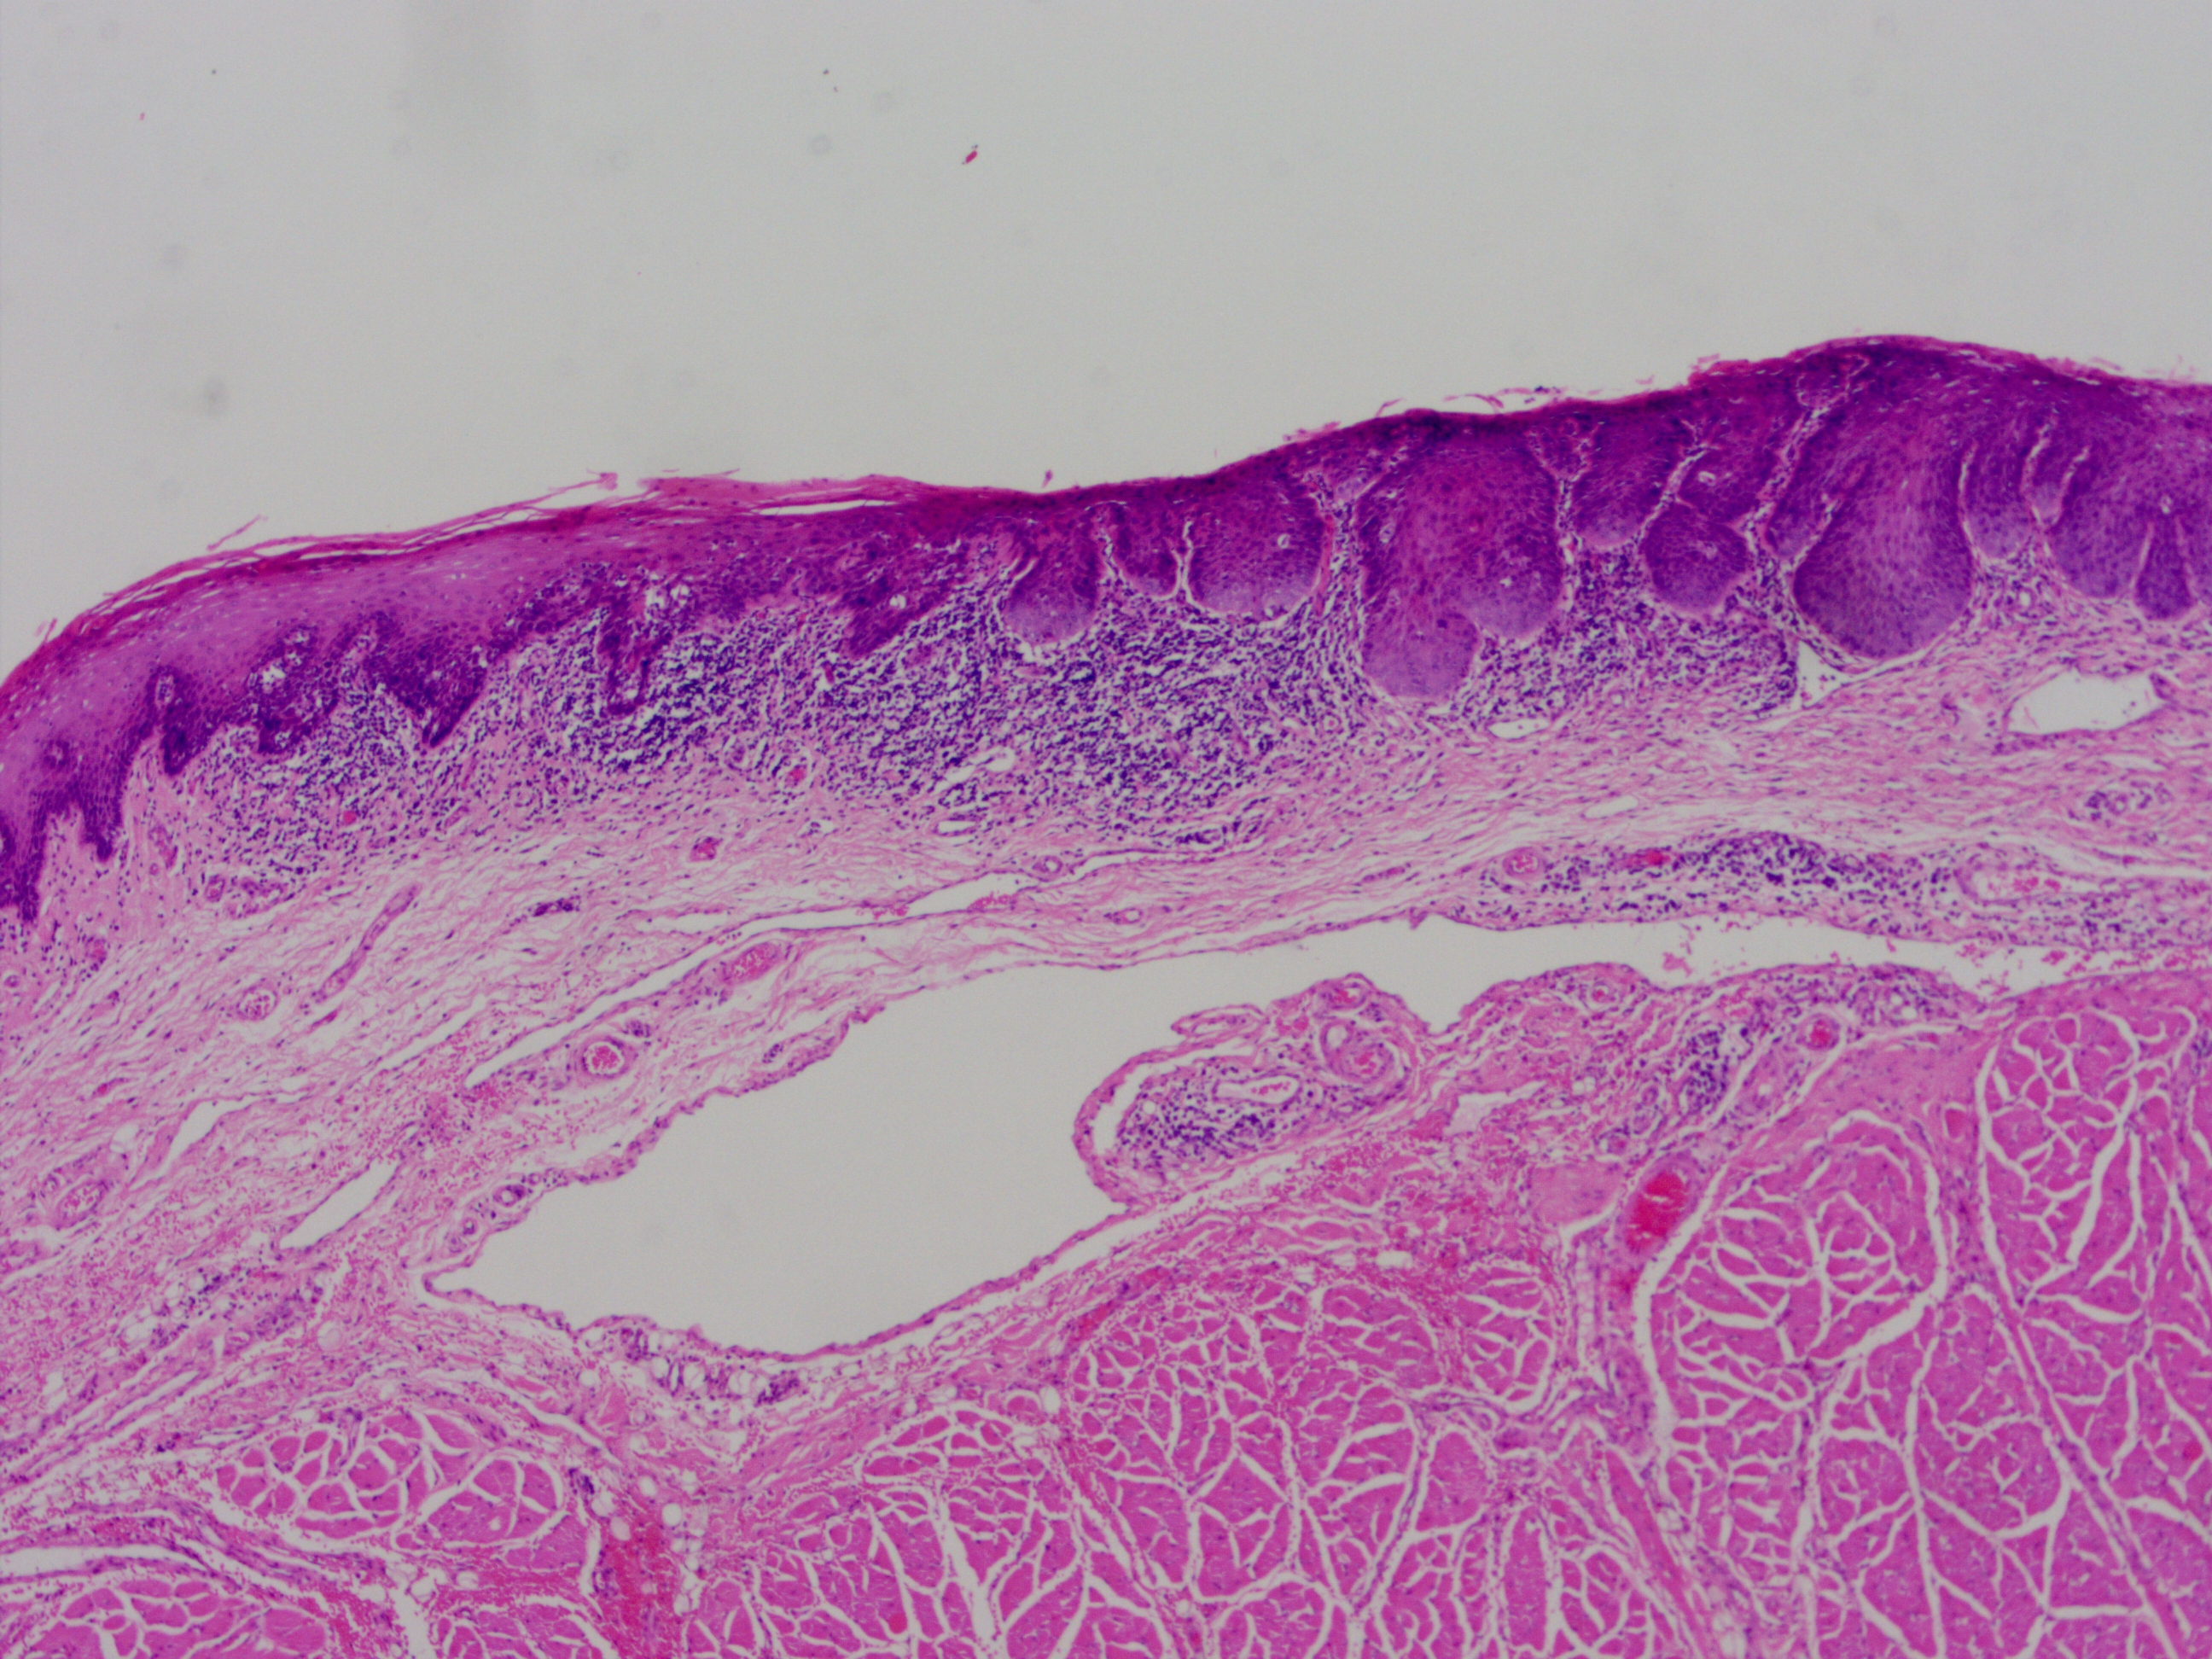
(H&E, original magnification x40)
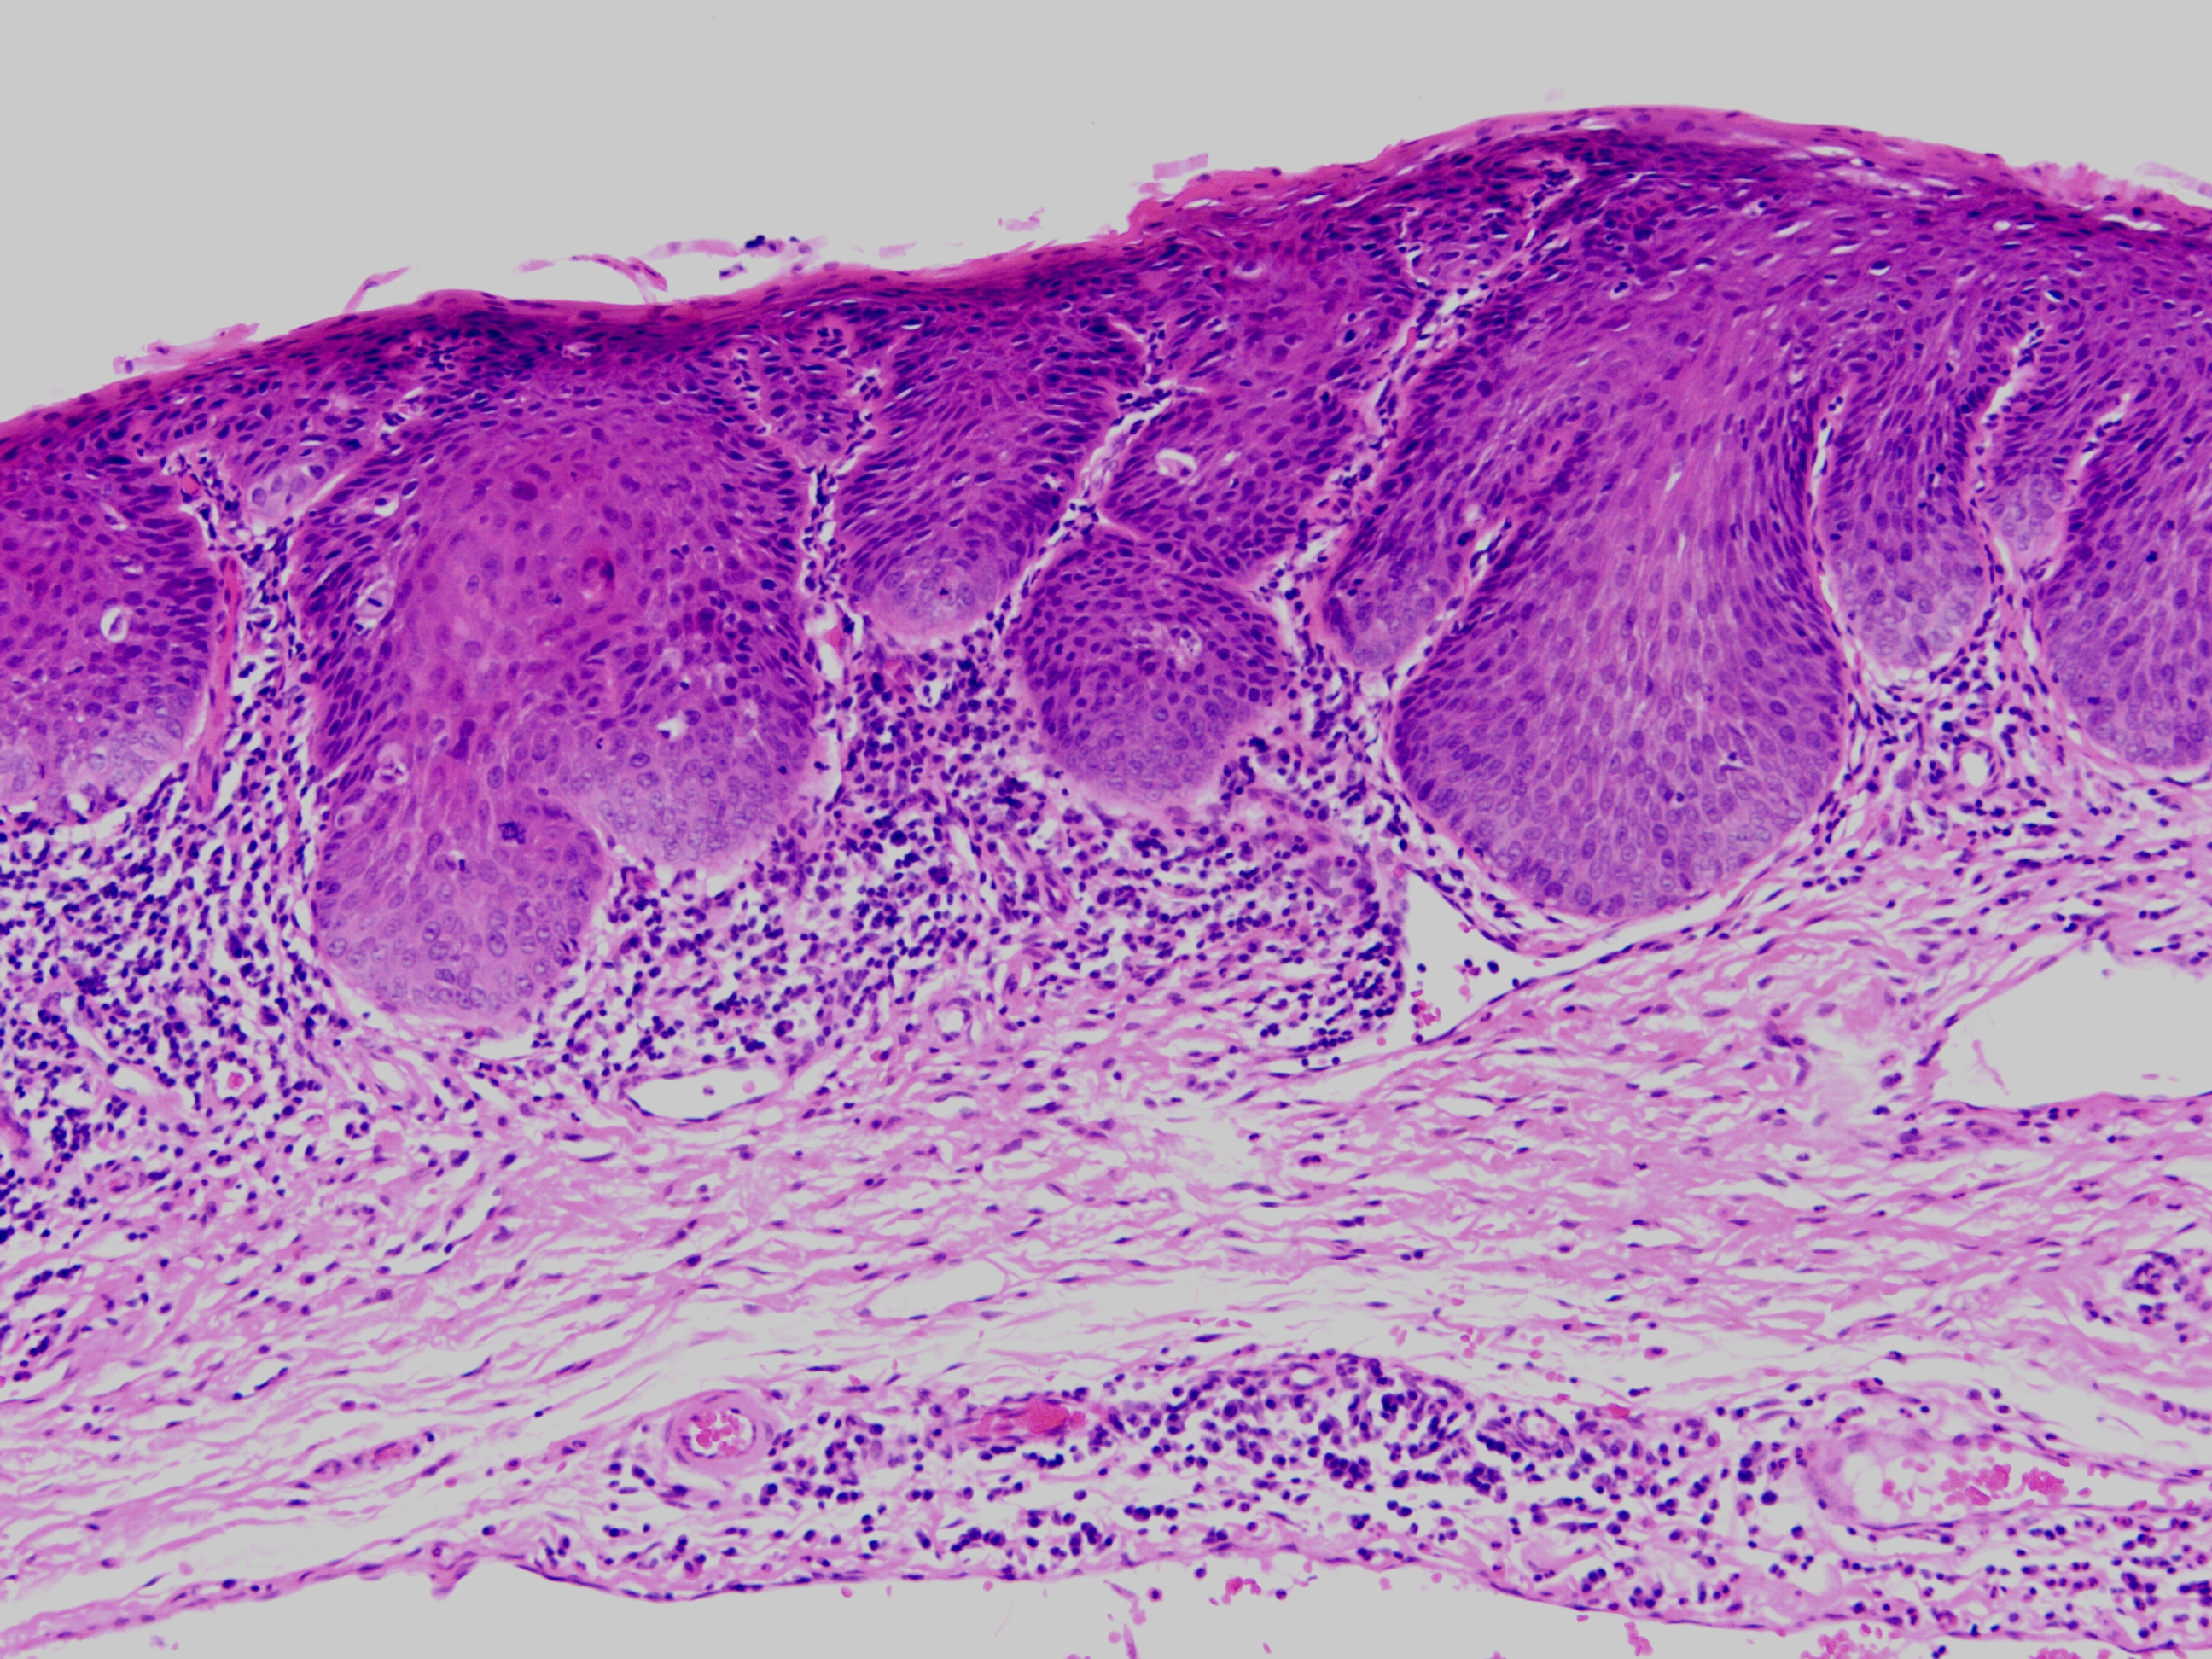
(H&E, original magnification x100)
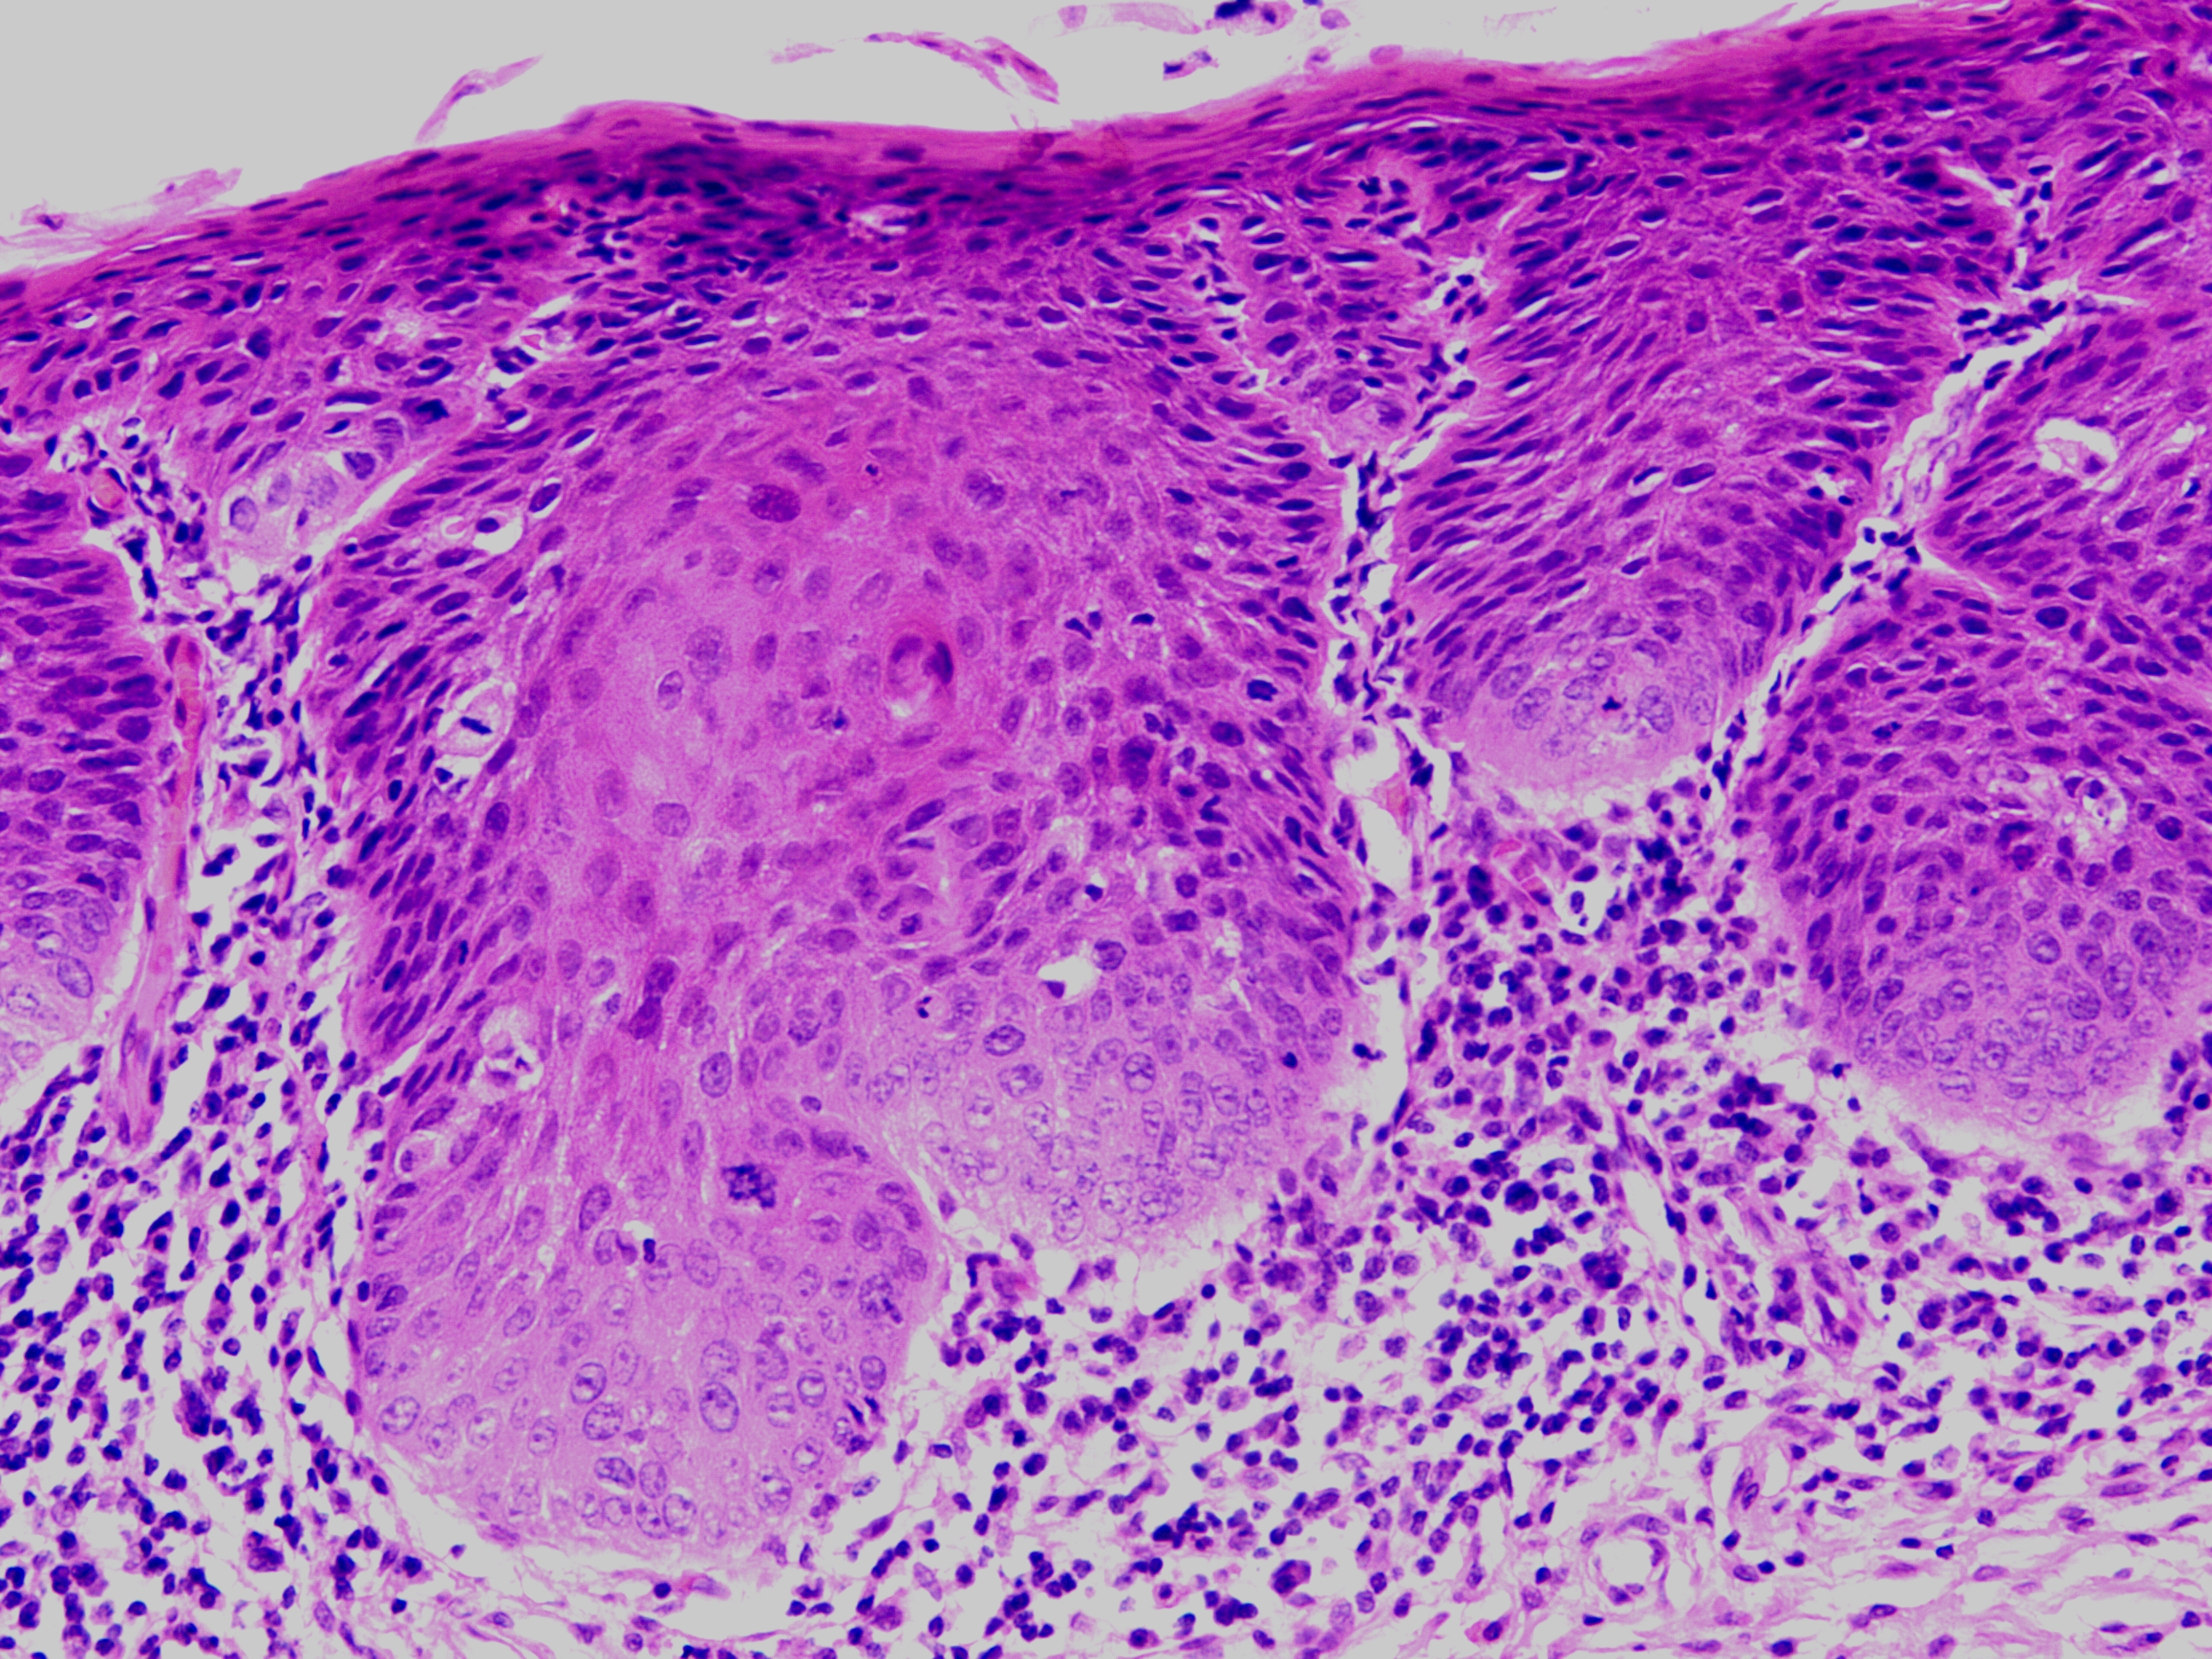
(H&E, original magnification x200)
Formalin-fixed, paraffin-embedded tissue from the tongue, stained with H&E; three microscope photos from the lesion.
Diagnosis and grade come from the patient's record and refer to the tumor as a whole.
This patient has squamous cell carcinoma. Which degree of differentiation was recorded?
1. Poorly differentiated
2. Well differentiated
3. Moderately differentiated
Well differentiated (option 2).